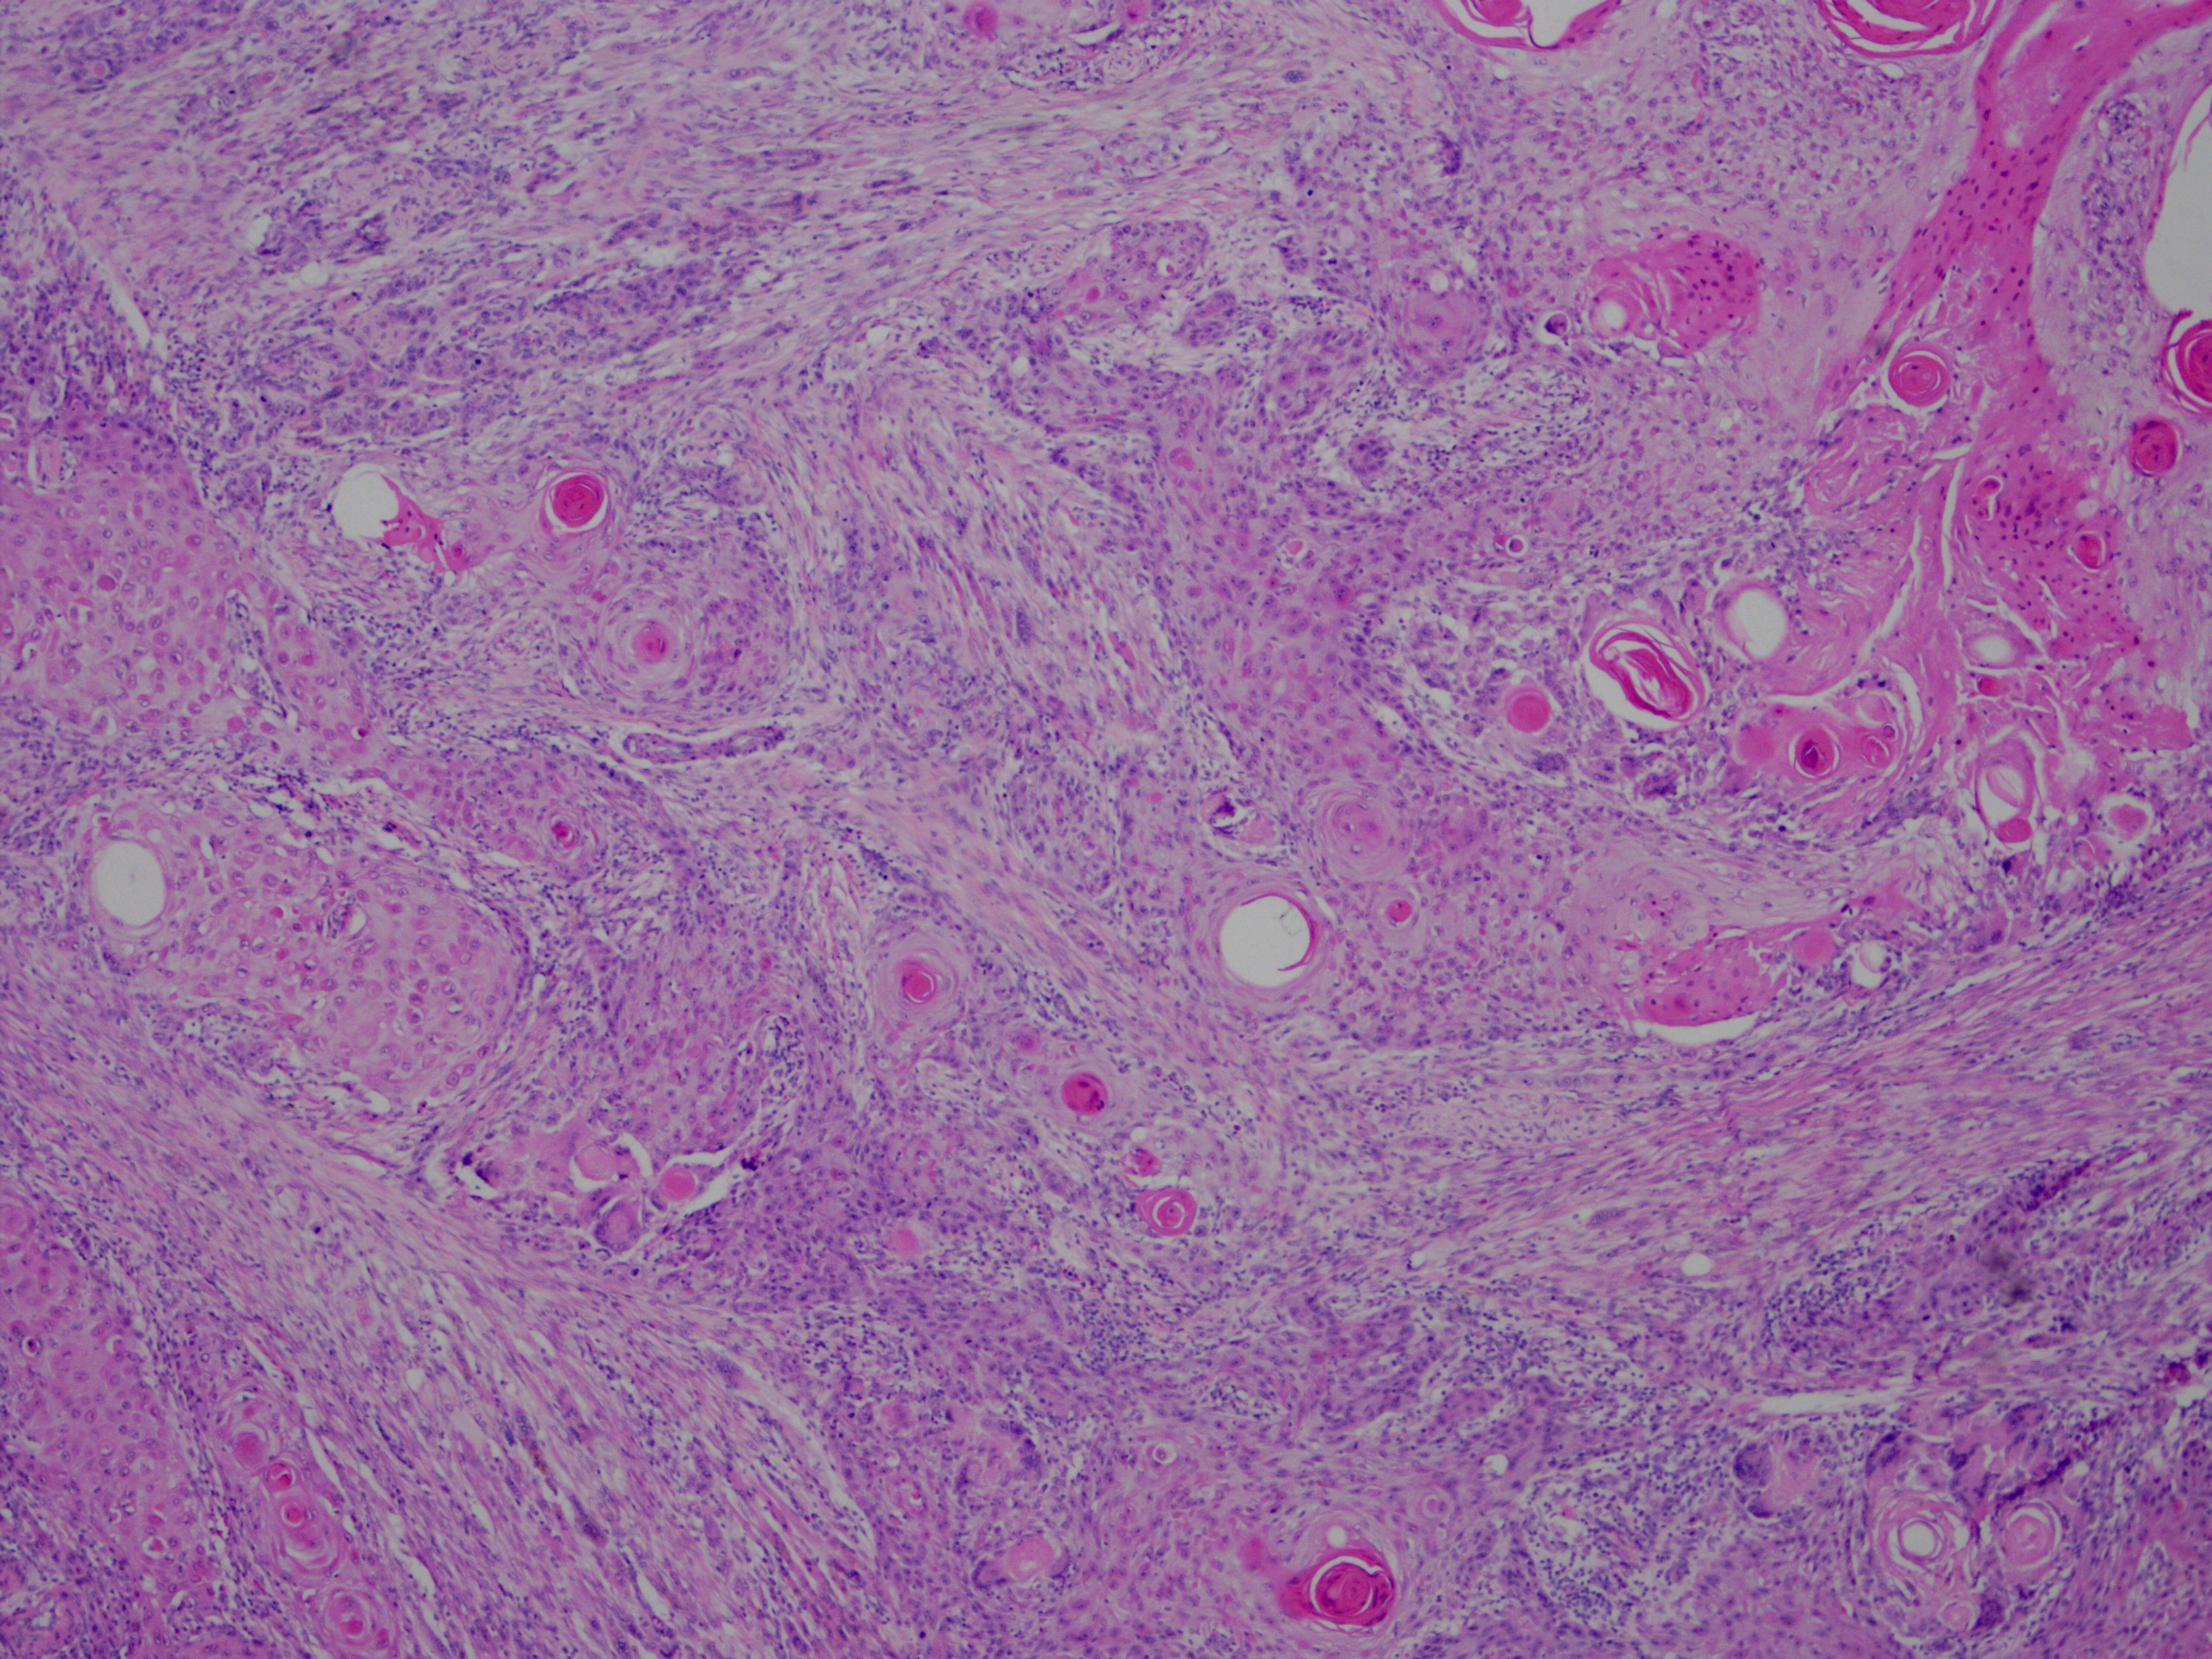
(H&E, ×40)
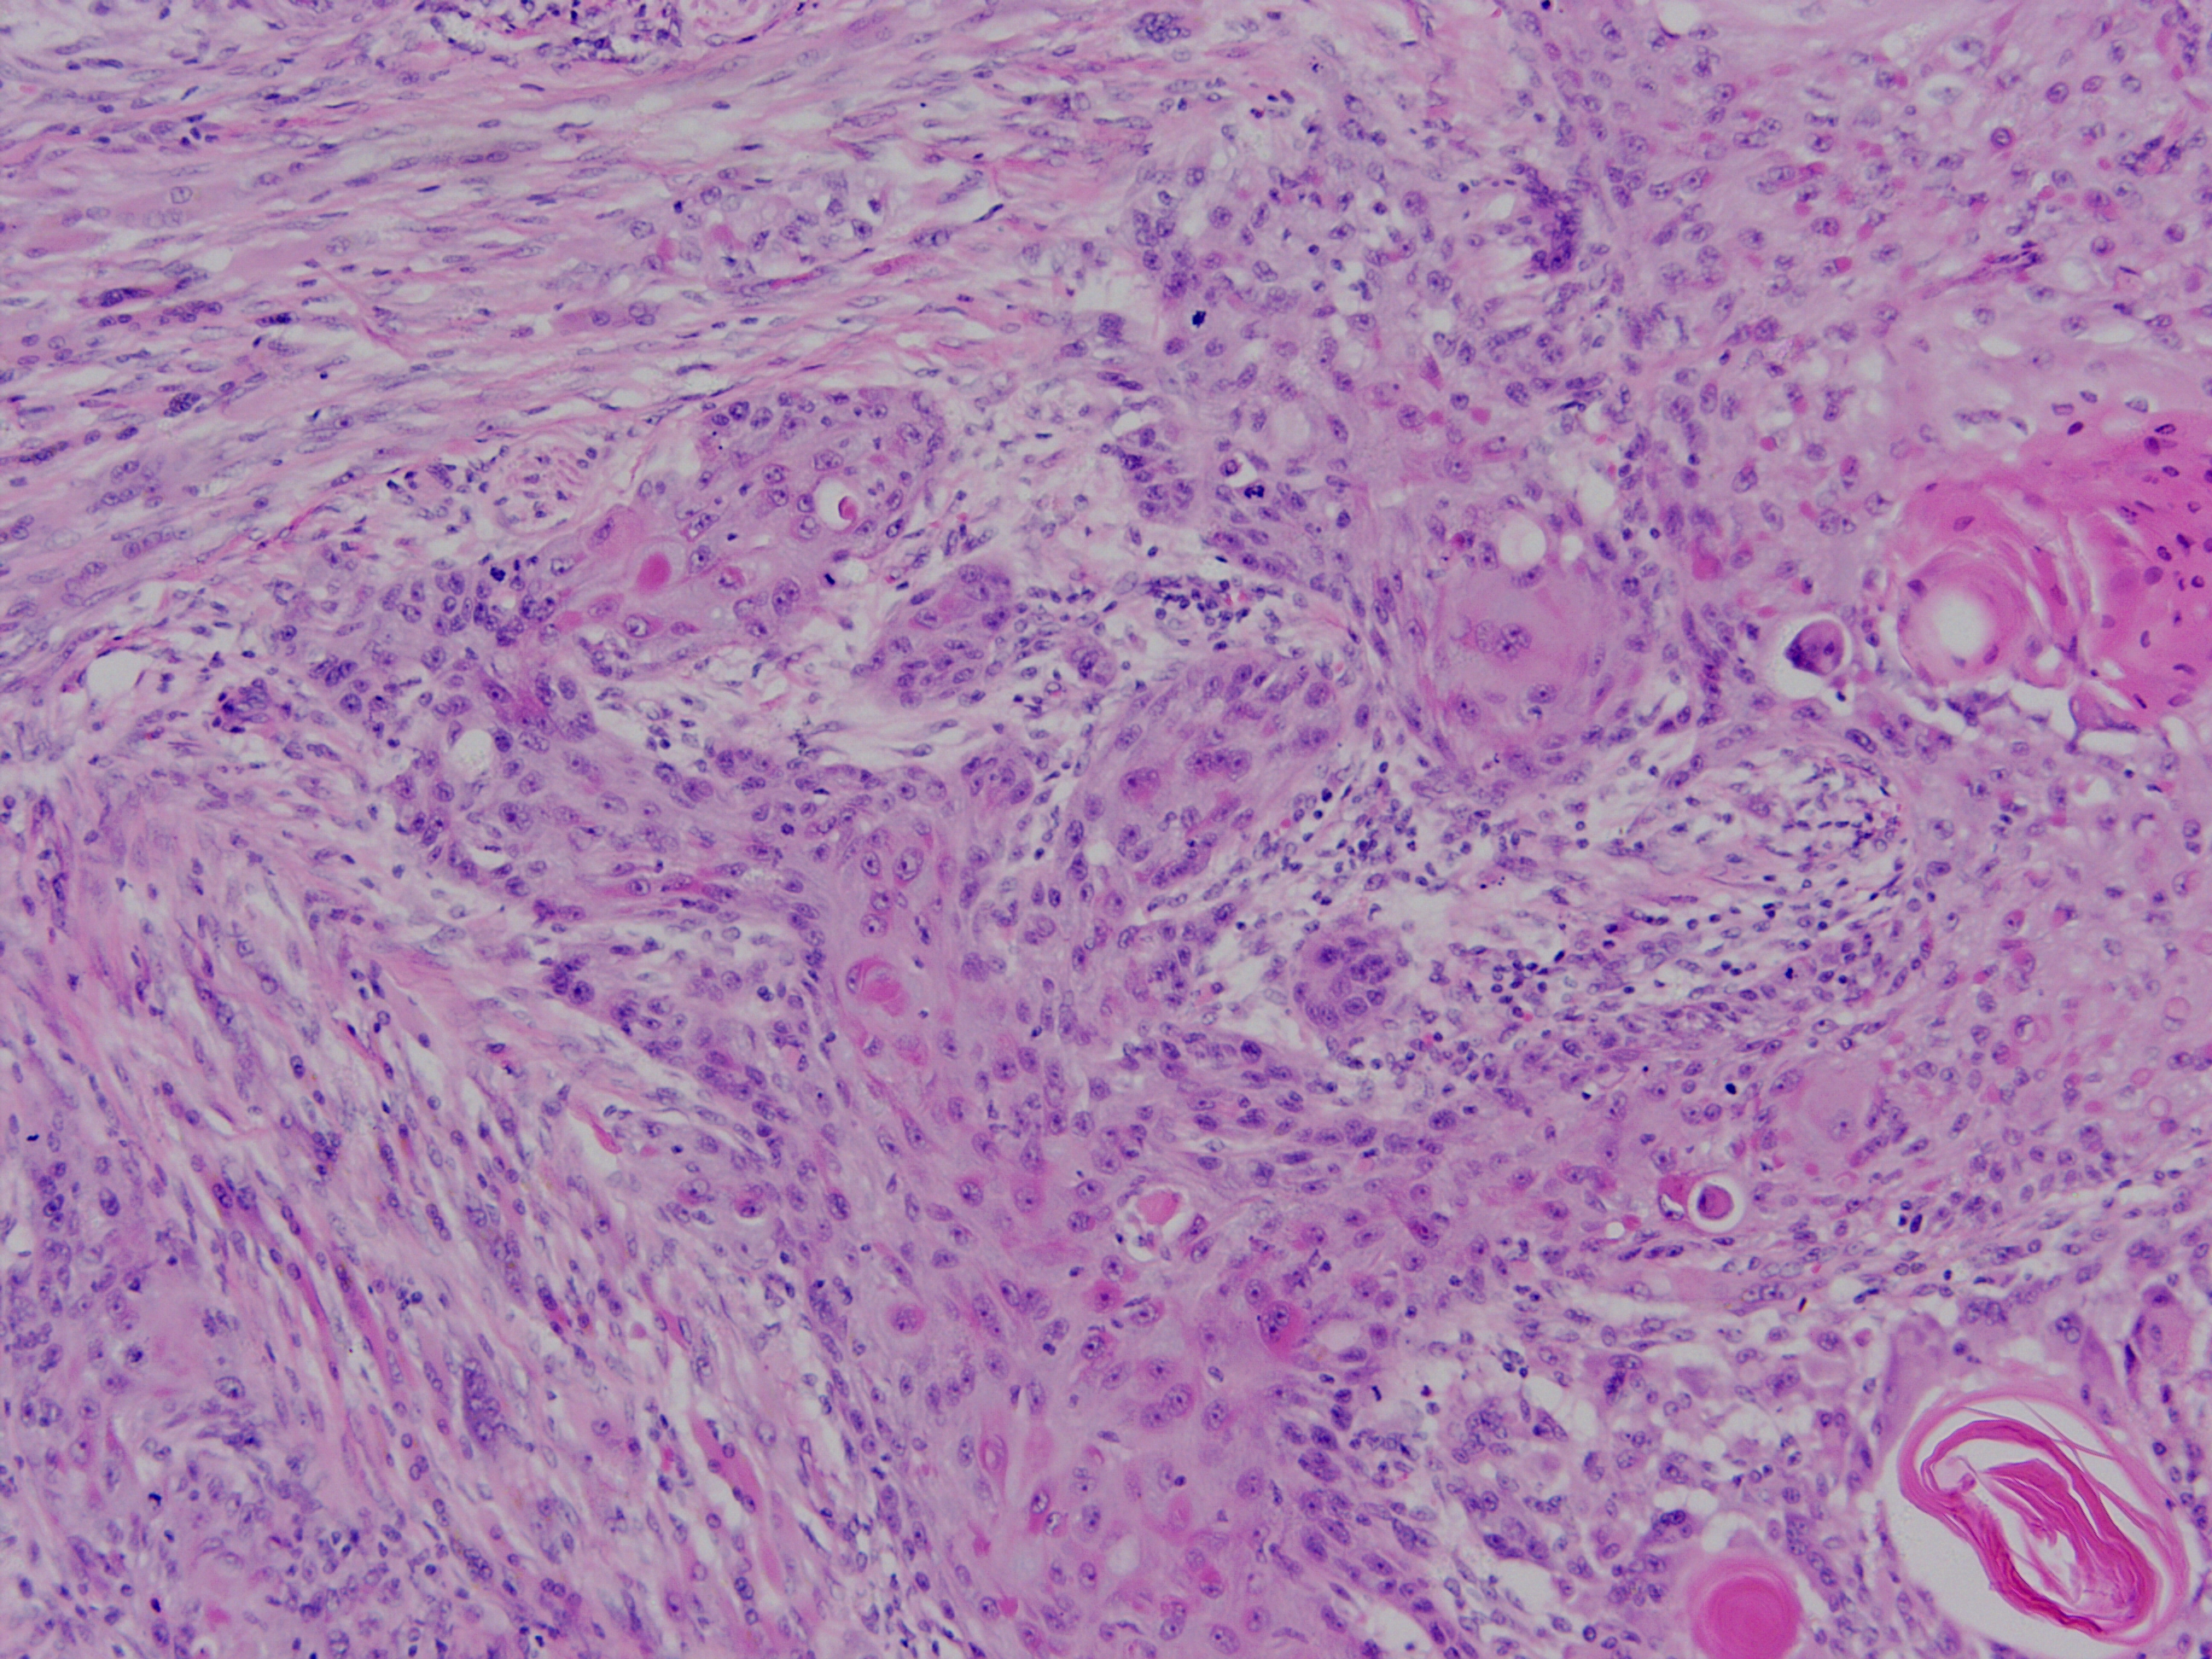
(H&E, ×100)
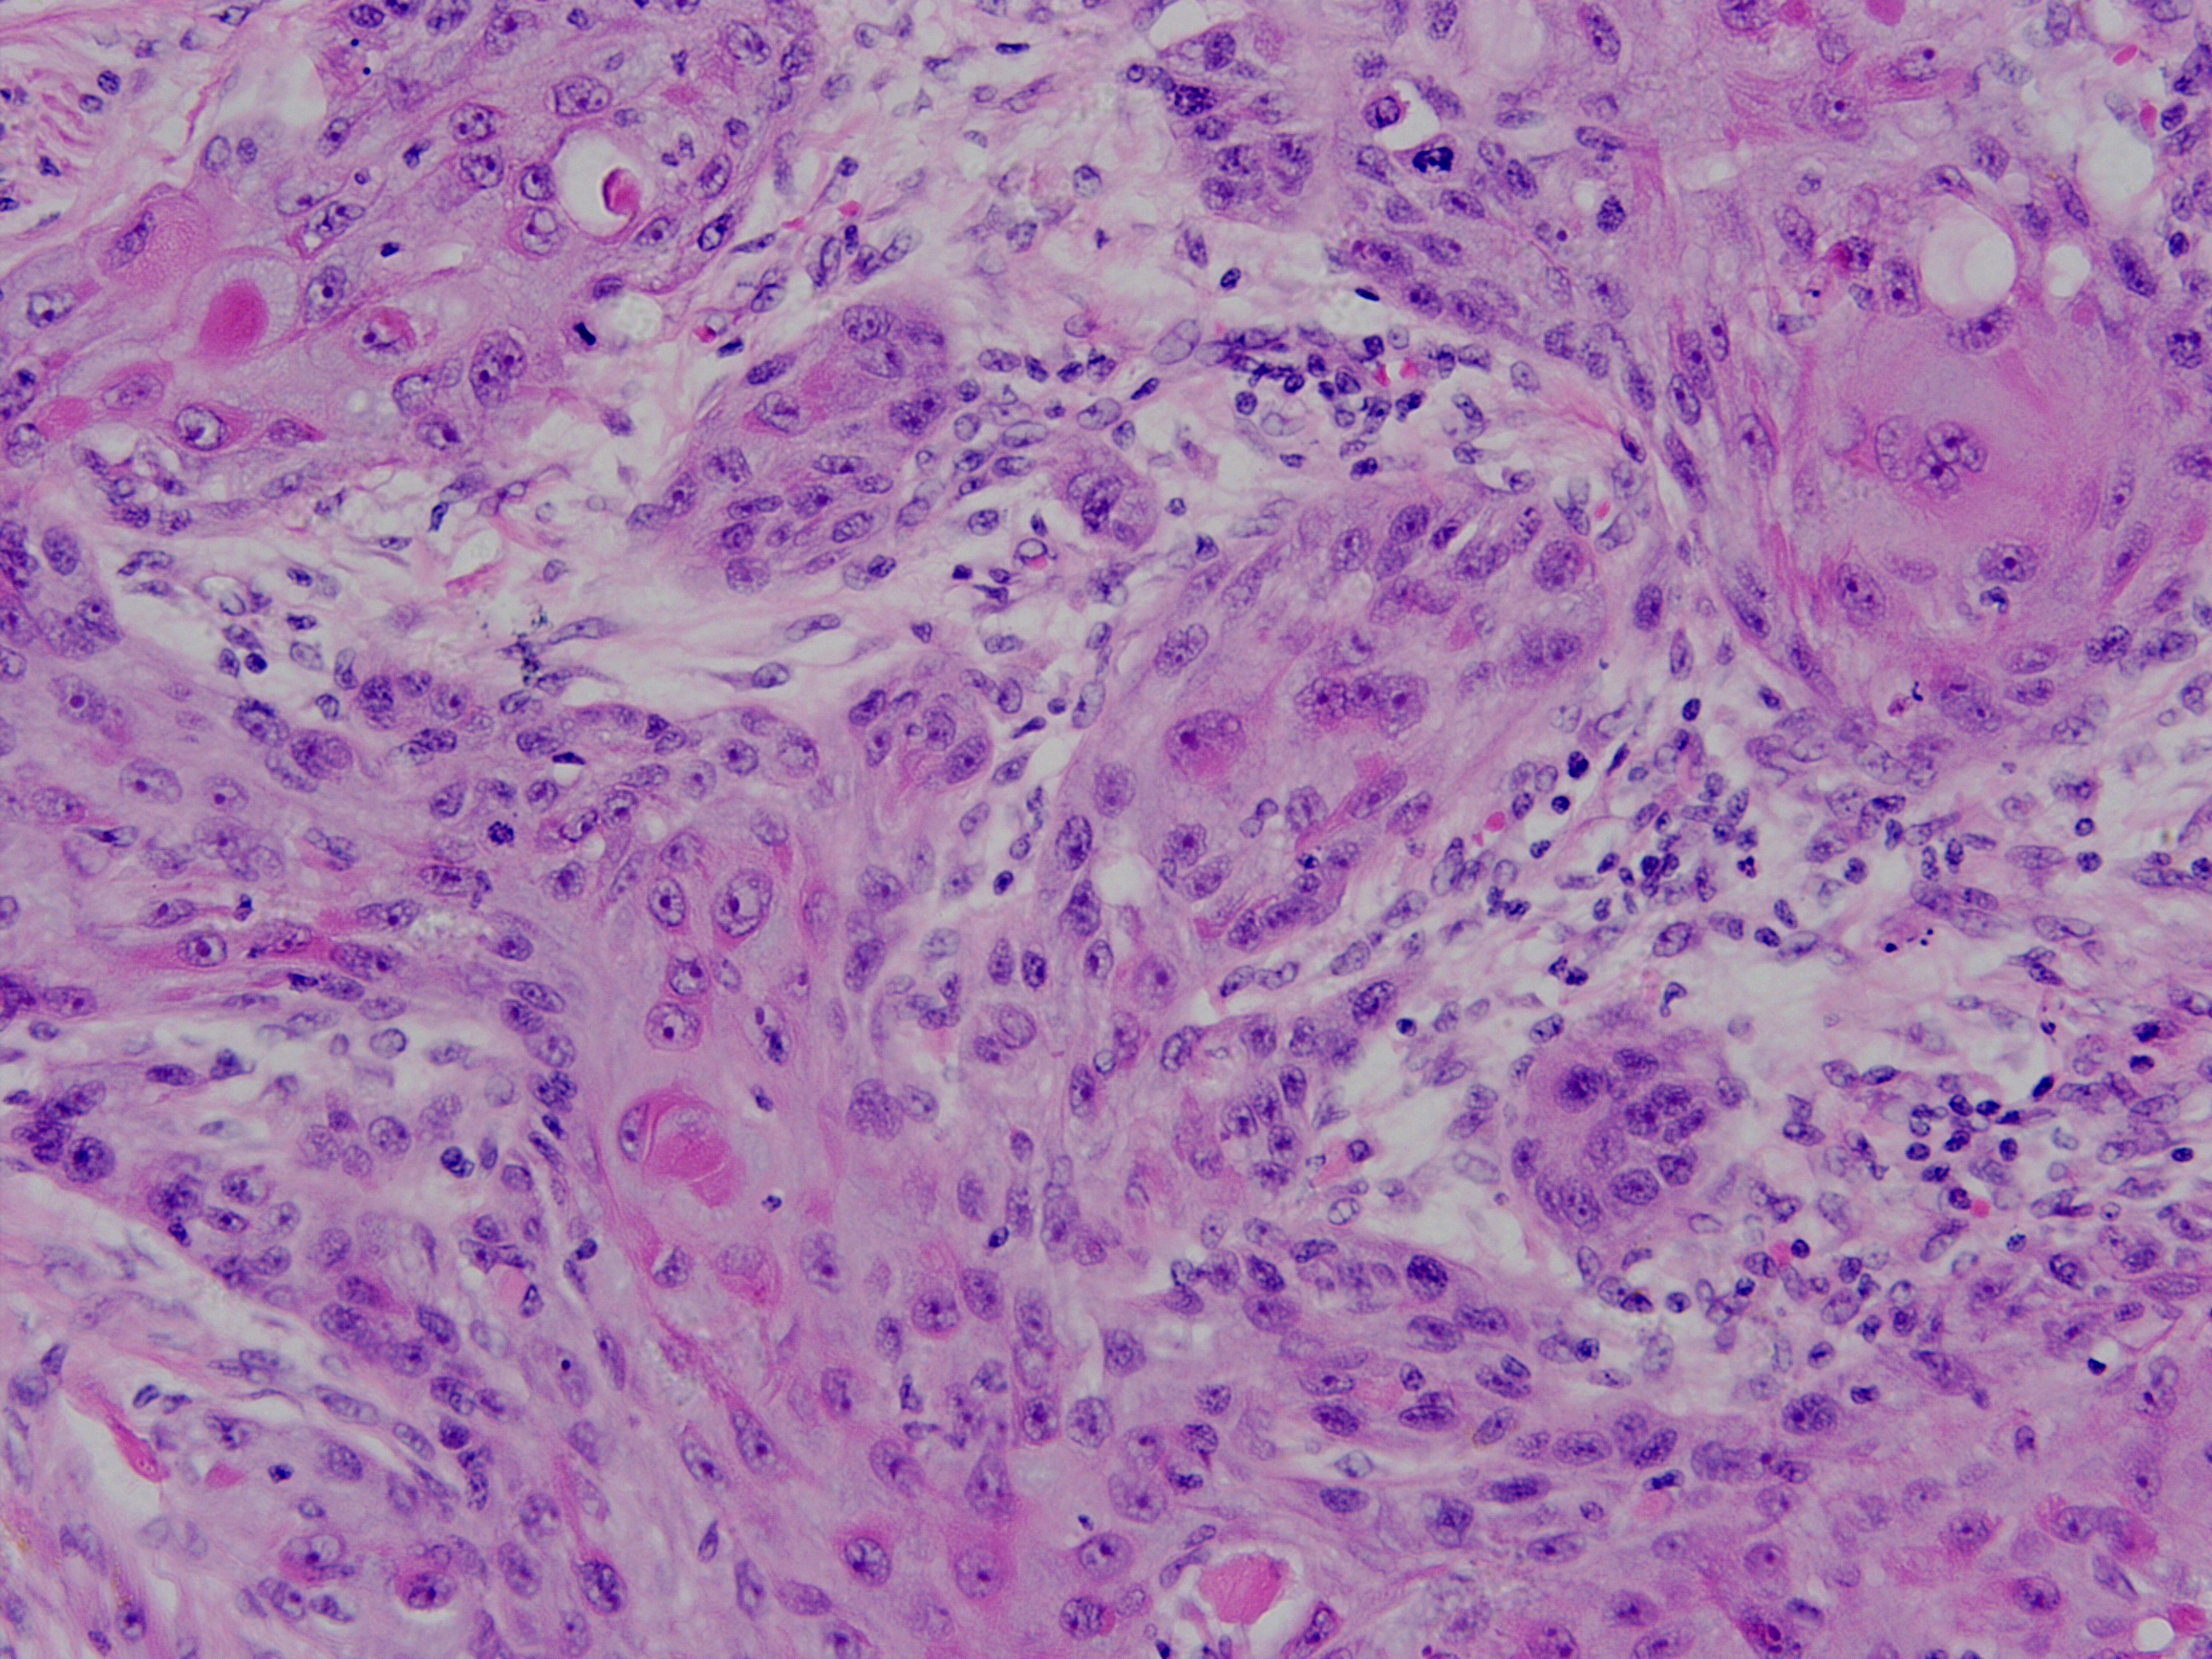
(H&E, ×200)
Hematoxylin and eosin section from the tongue, with the central part of the tumor photographed through the microscope.
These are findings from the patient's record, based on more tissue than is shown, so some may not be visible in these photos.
Diagnosis: oral squamous cell carcinoma
Tumor differentiation: moderately differentiated
Perineural invasion: noted
Intravascular tumor emboli: not noted
Lymph node metastasis: noted
Resection margin: clear of tumor